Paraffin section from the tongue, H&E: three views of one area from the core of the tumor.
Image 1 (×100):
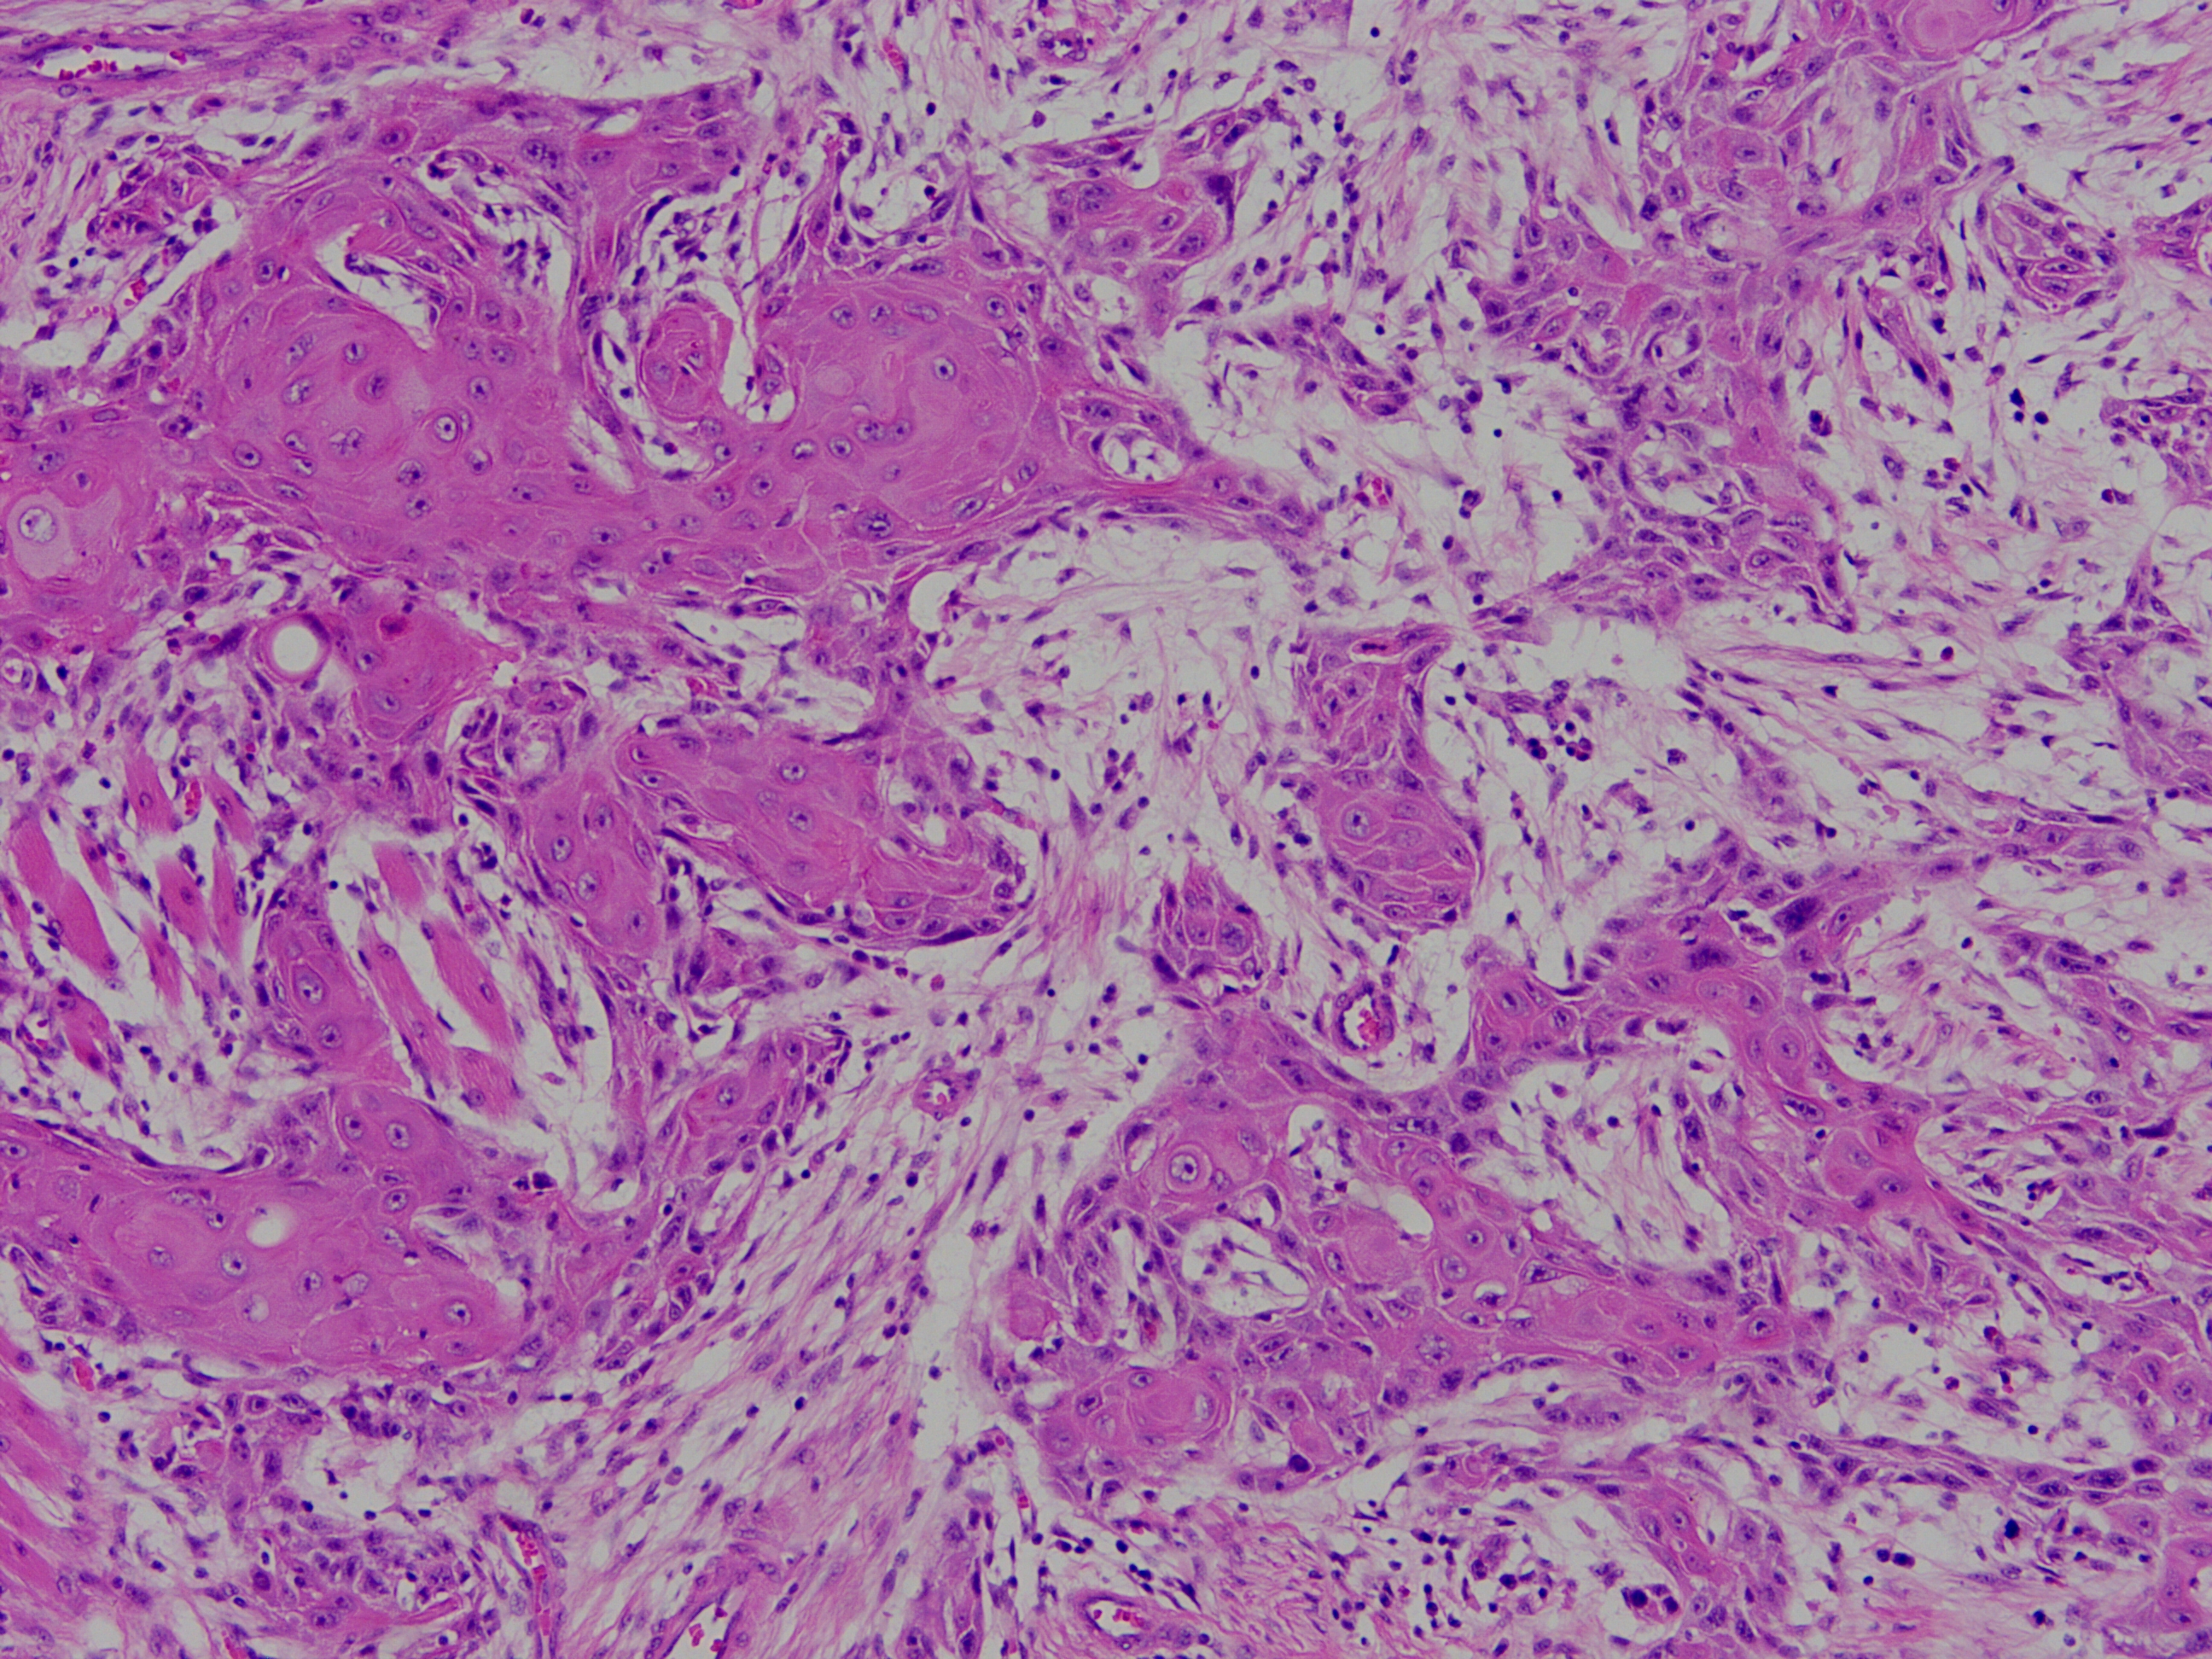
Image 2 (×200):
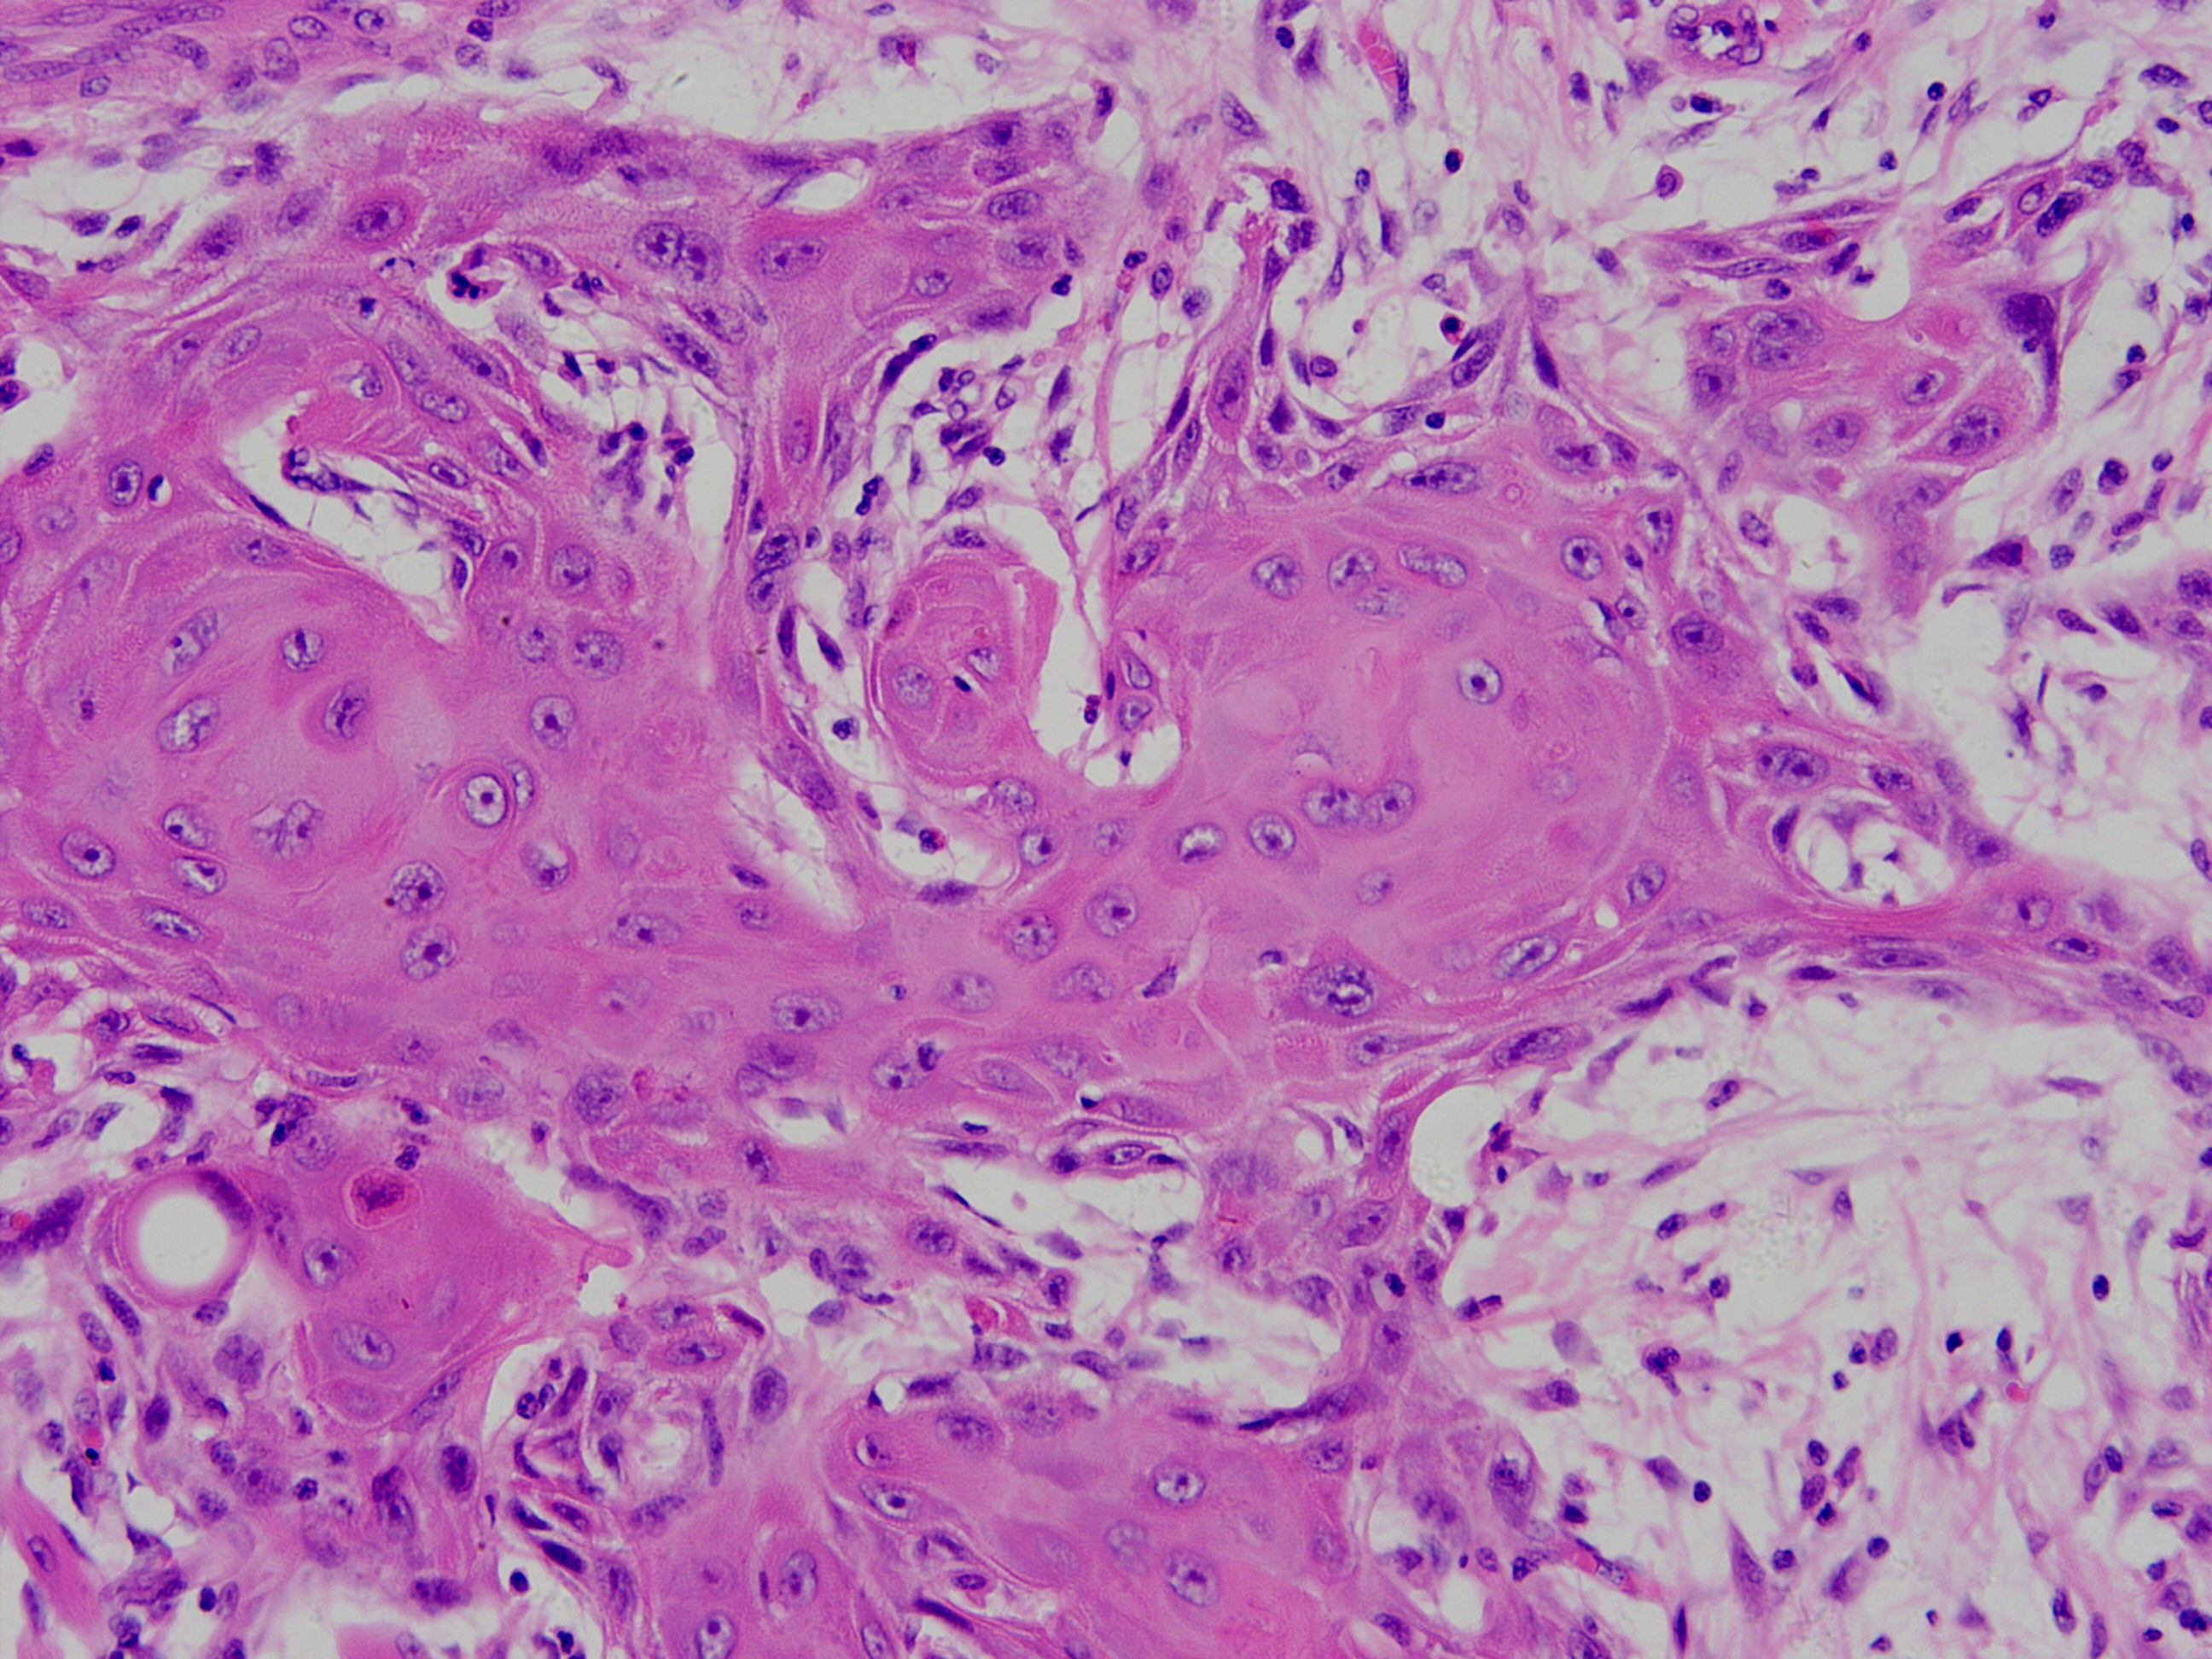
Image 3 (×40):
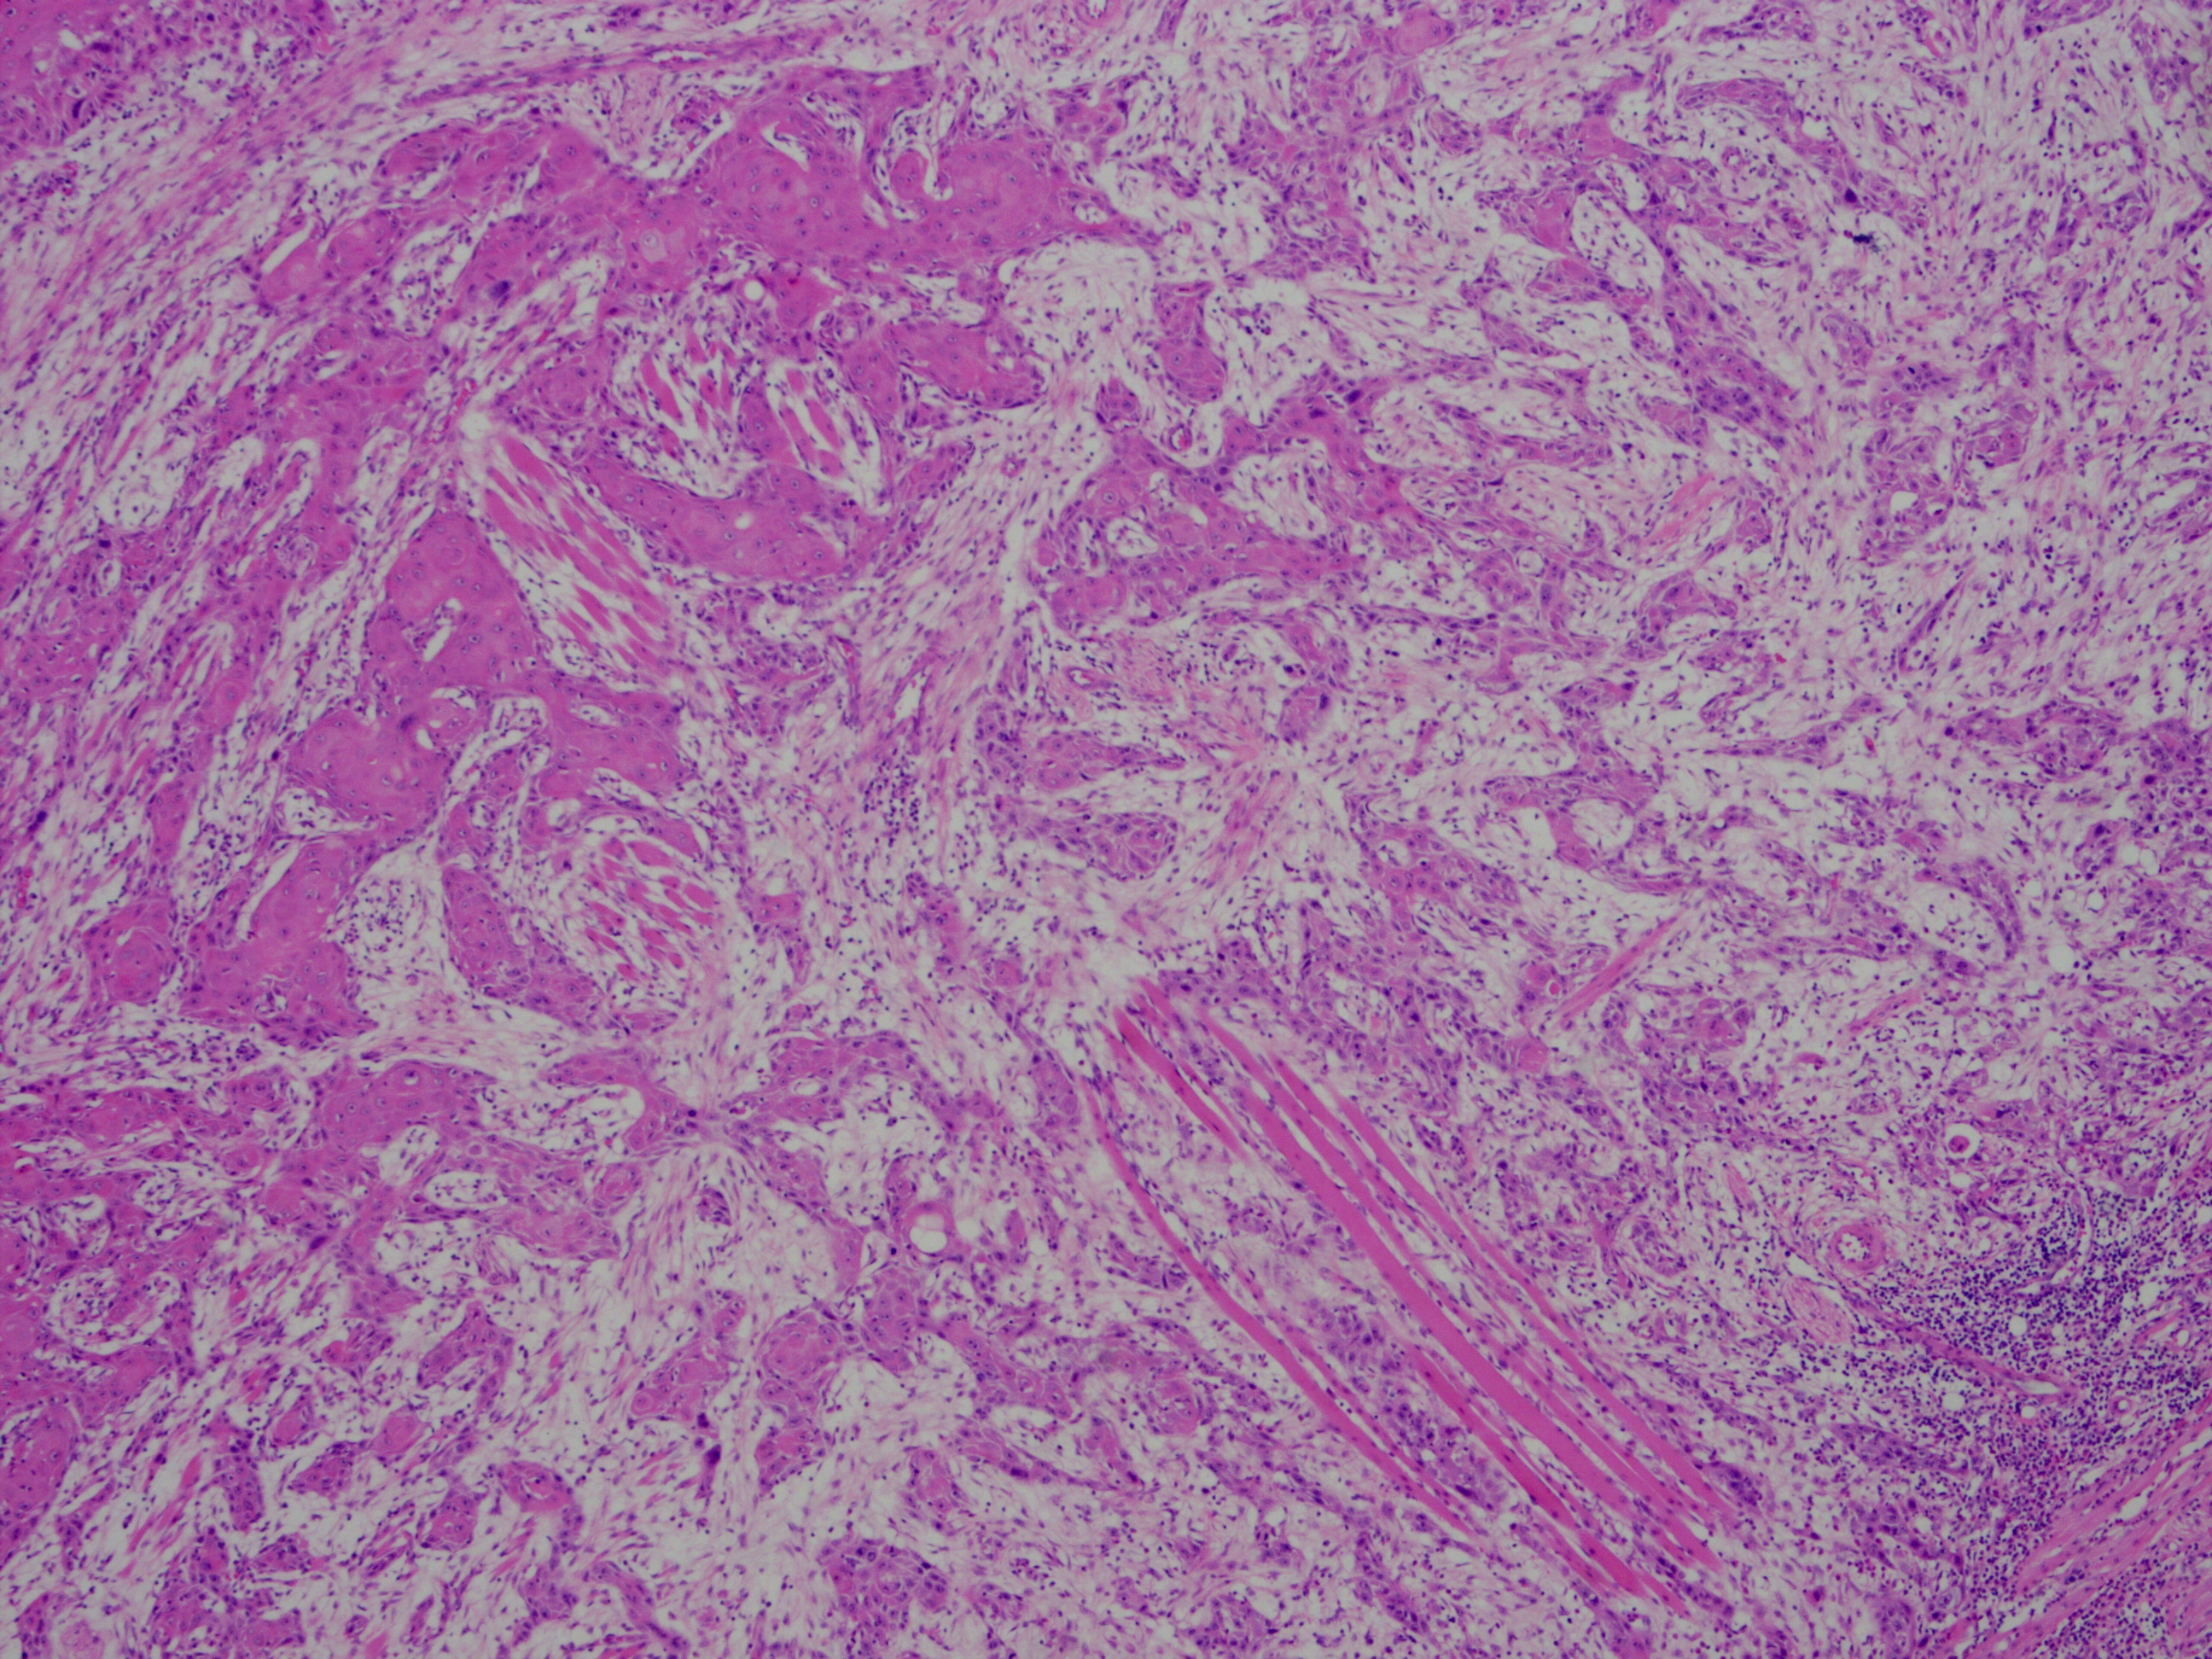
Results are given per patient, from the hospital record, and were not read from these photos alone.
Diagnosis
Moderately differentiated oral squamous cell carcinoma.
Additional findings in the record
The record does not list intravascular tumor emboli, perineural invasion or regional lymph node metastasis. The resection margin was negative.